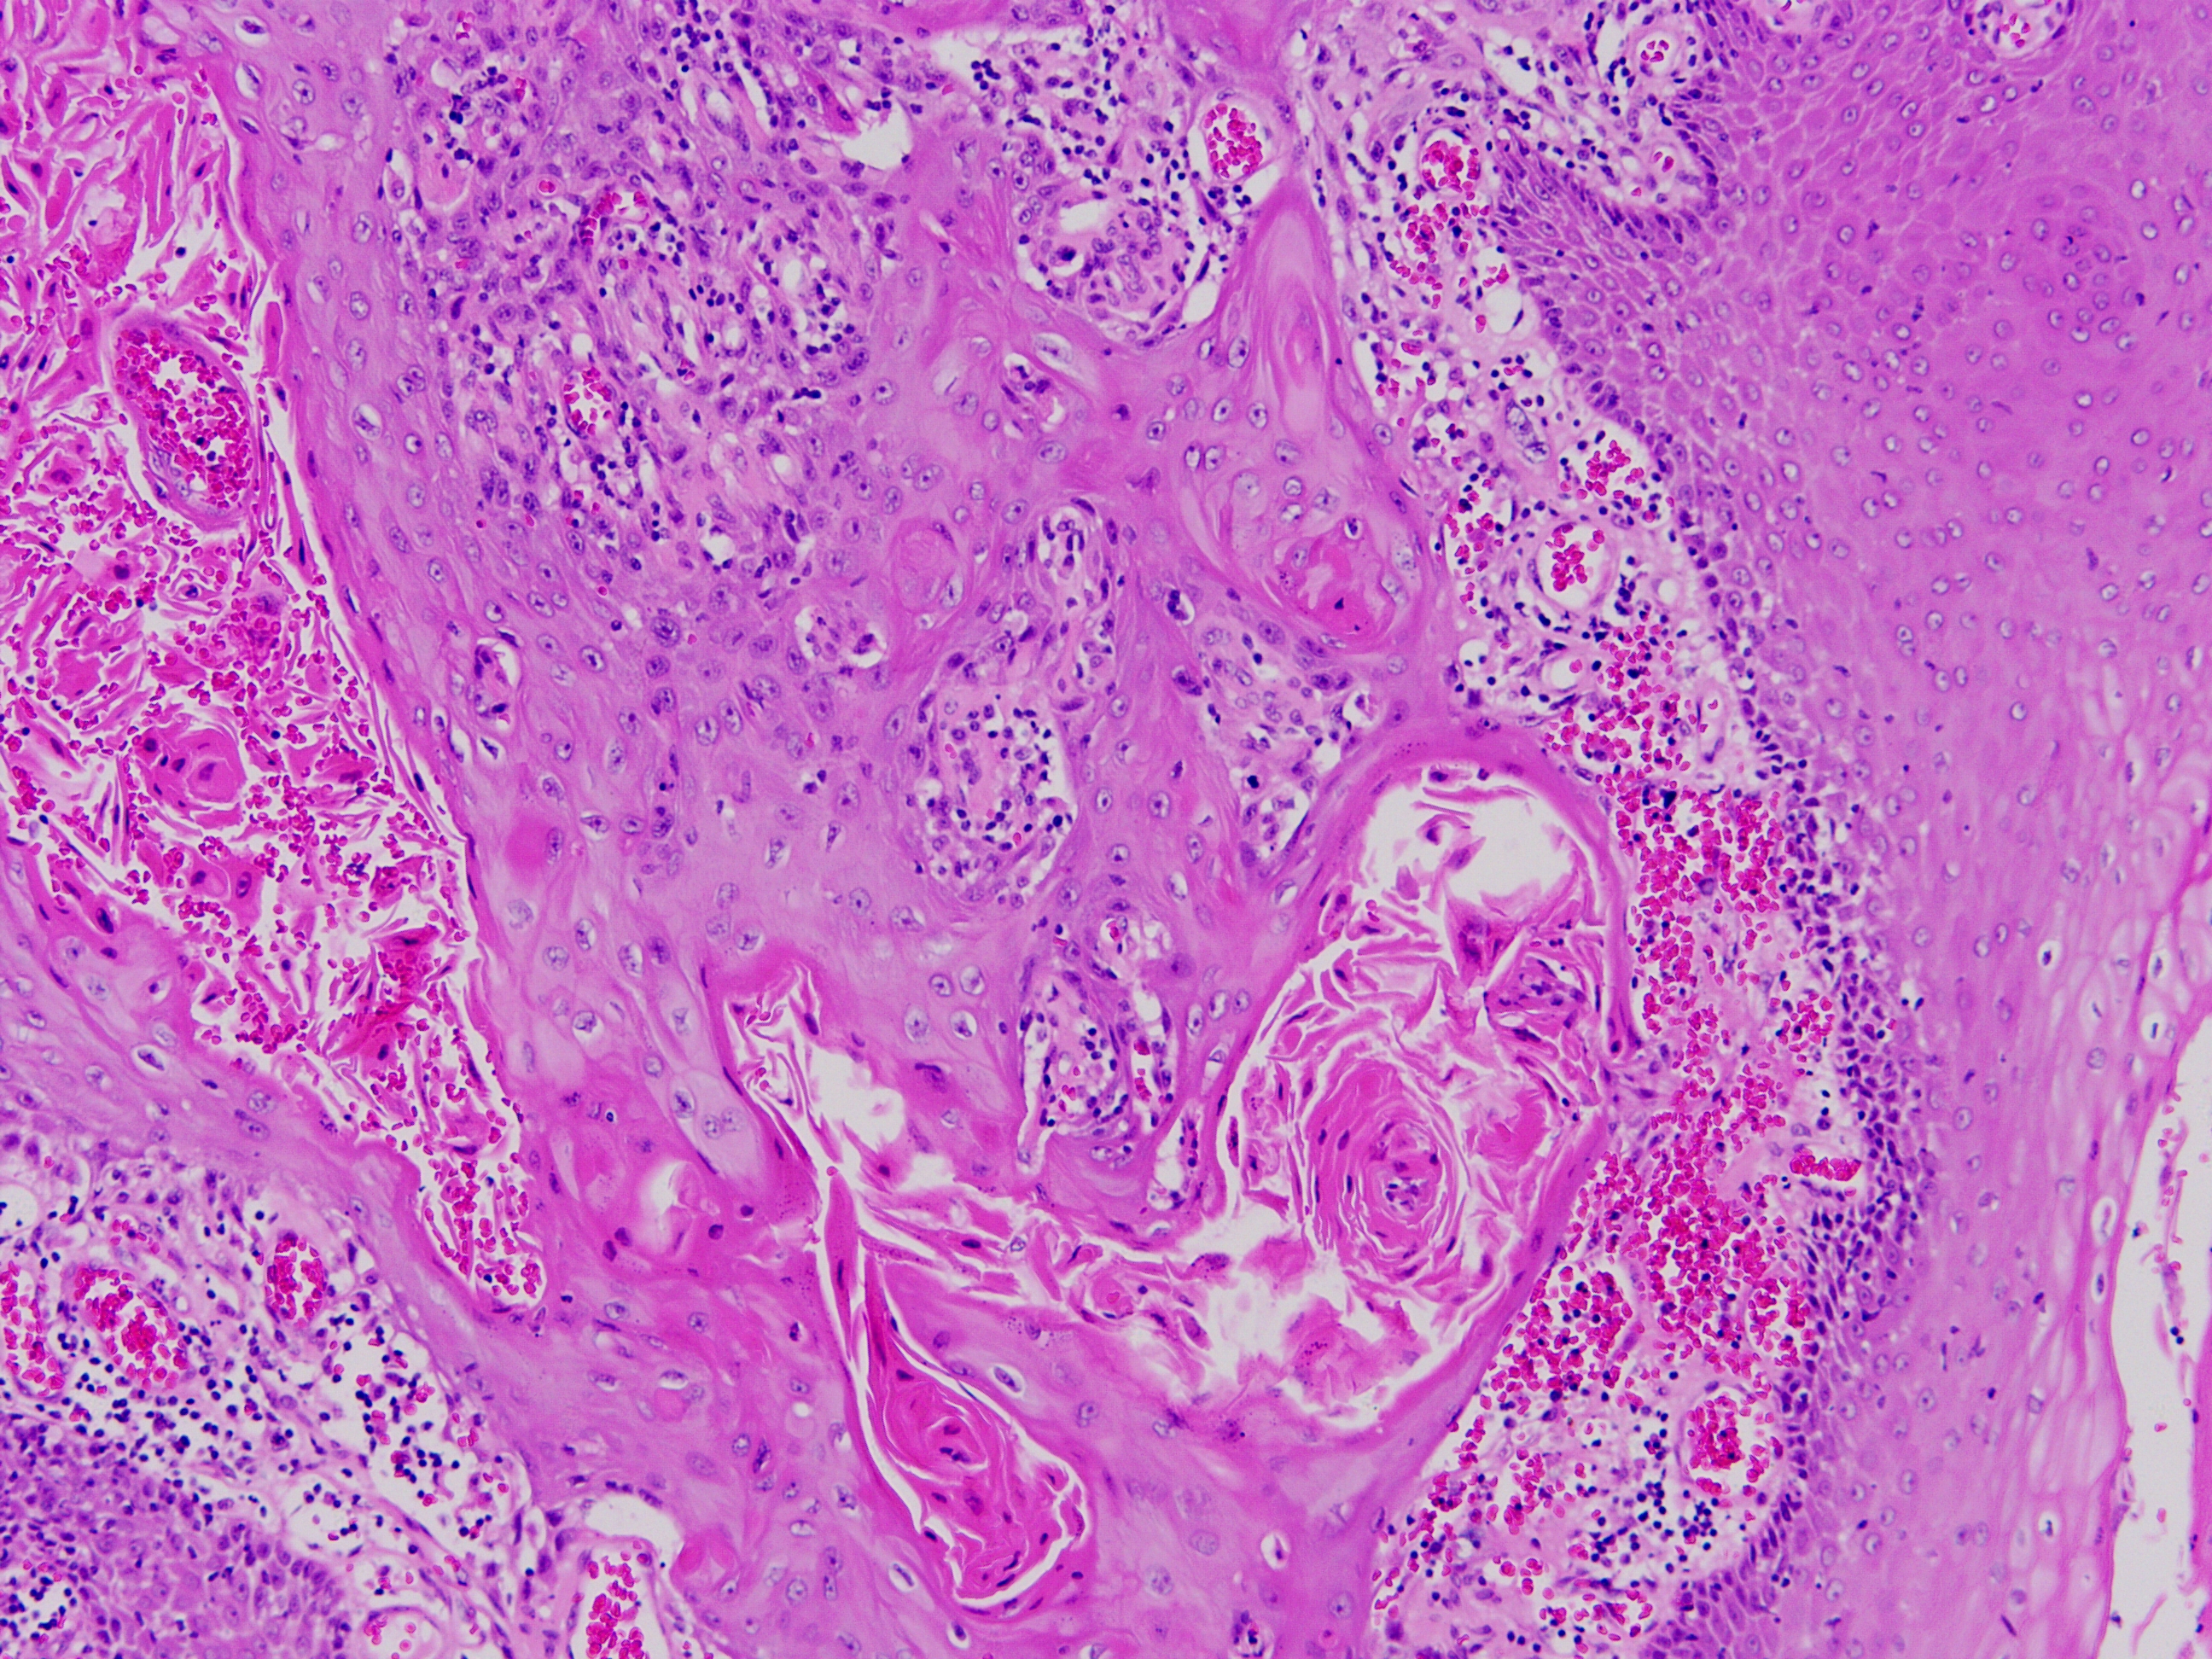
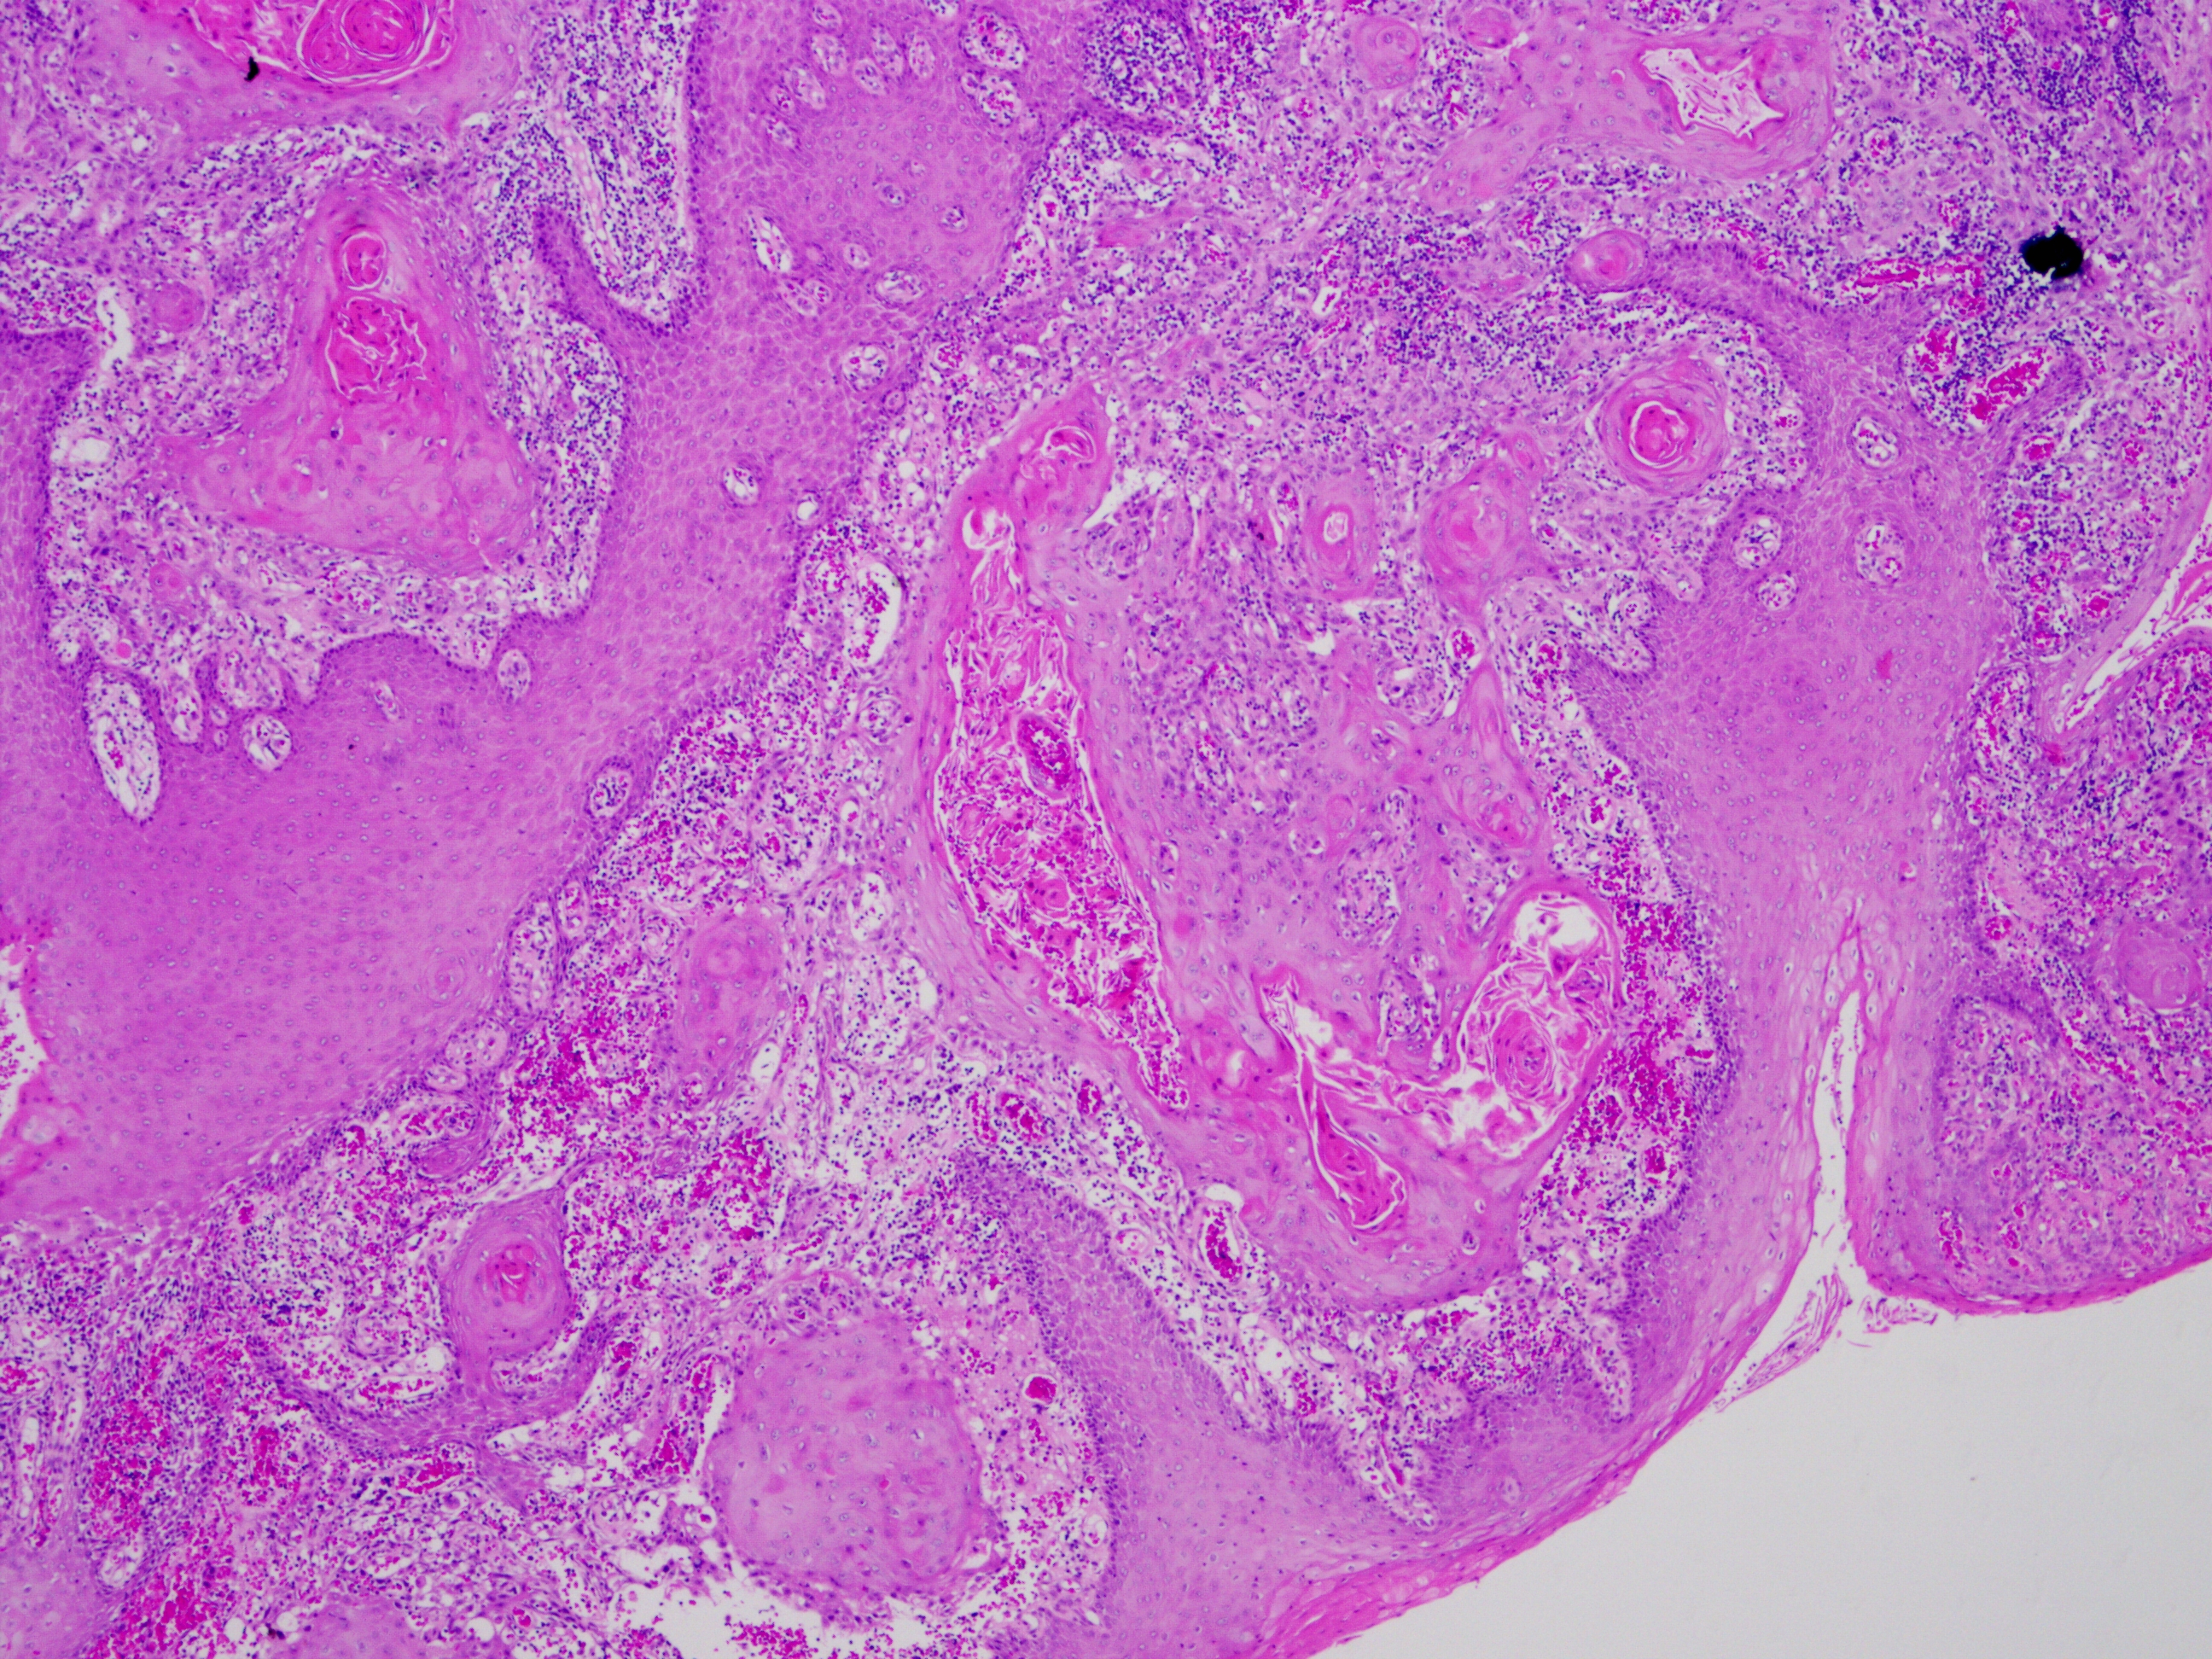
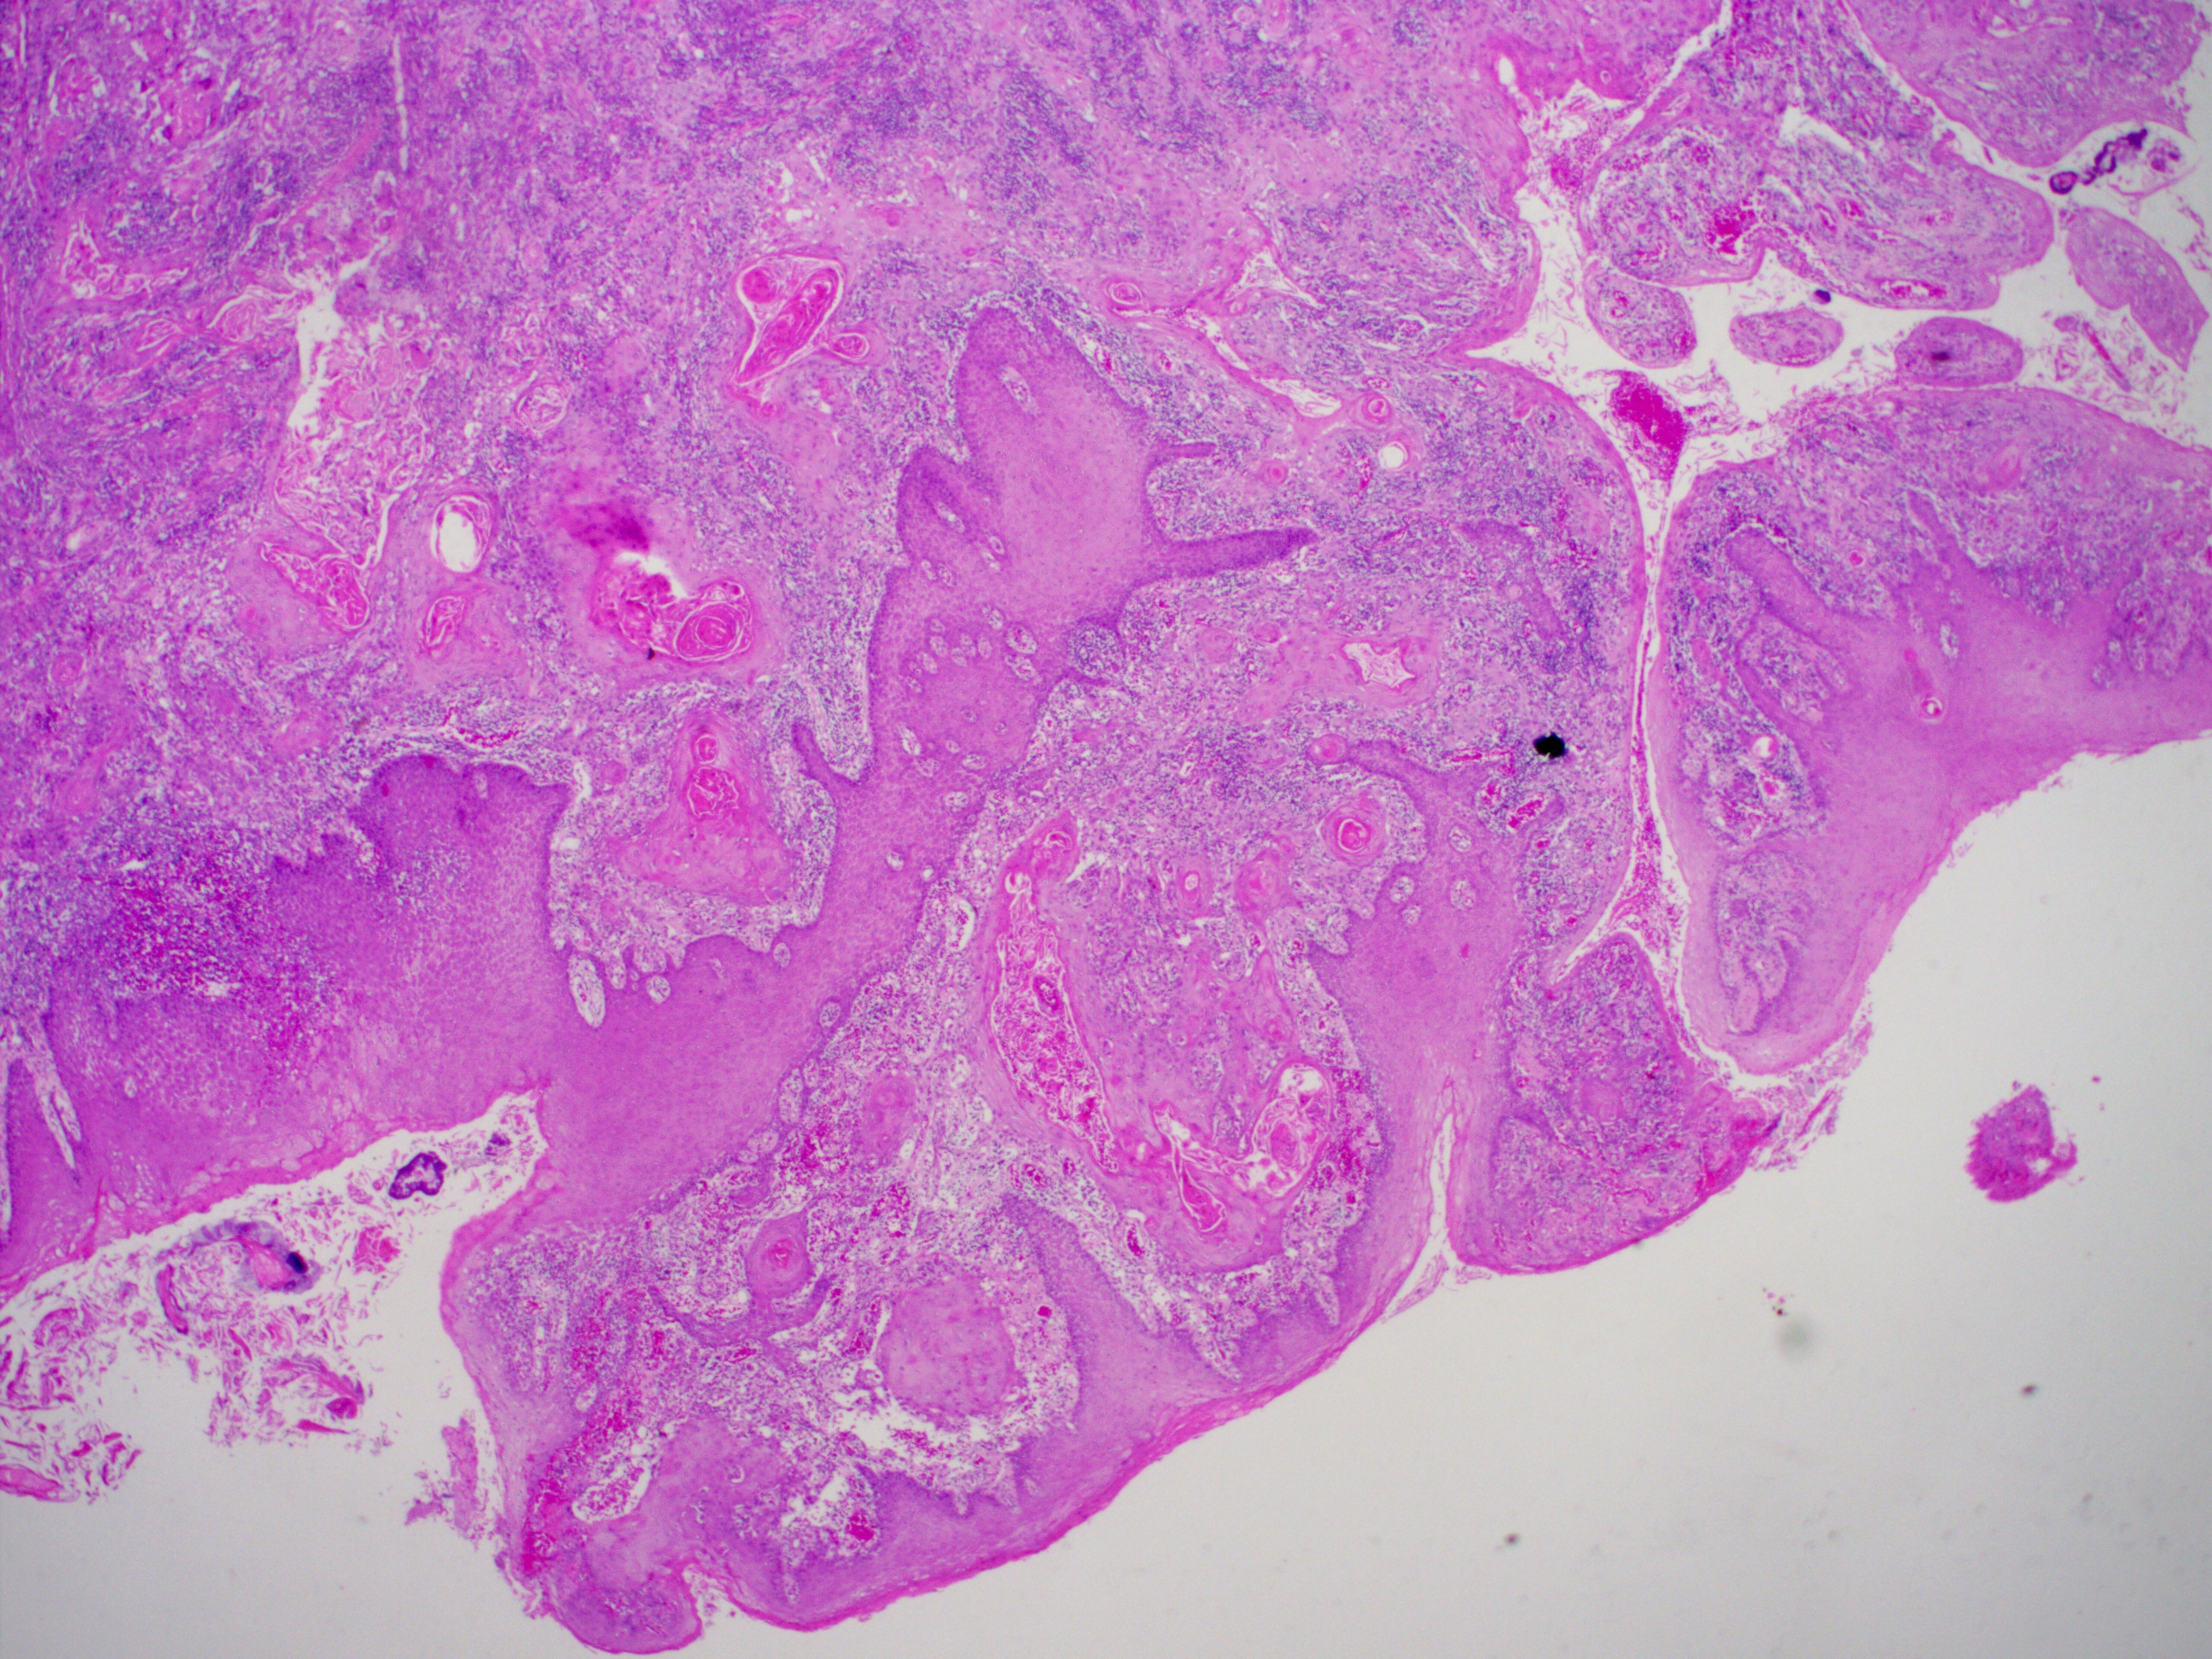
Paraffin section from the tongue, H&E: three microscope photos from the lesion with objectives of 10×, 4× and 2×, in that order.
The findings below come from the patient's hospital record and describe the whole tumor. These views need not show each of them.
The tumor was diagnosed as moderately differentiated squamous cell carcinoma (G2). Recorded findings include perineural invasion (PNI) and metastasis to head and neck lymph nodes. The record does not list vascular invasion. The surgical margin was negative.